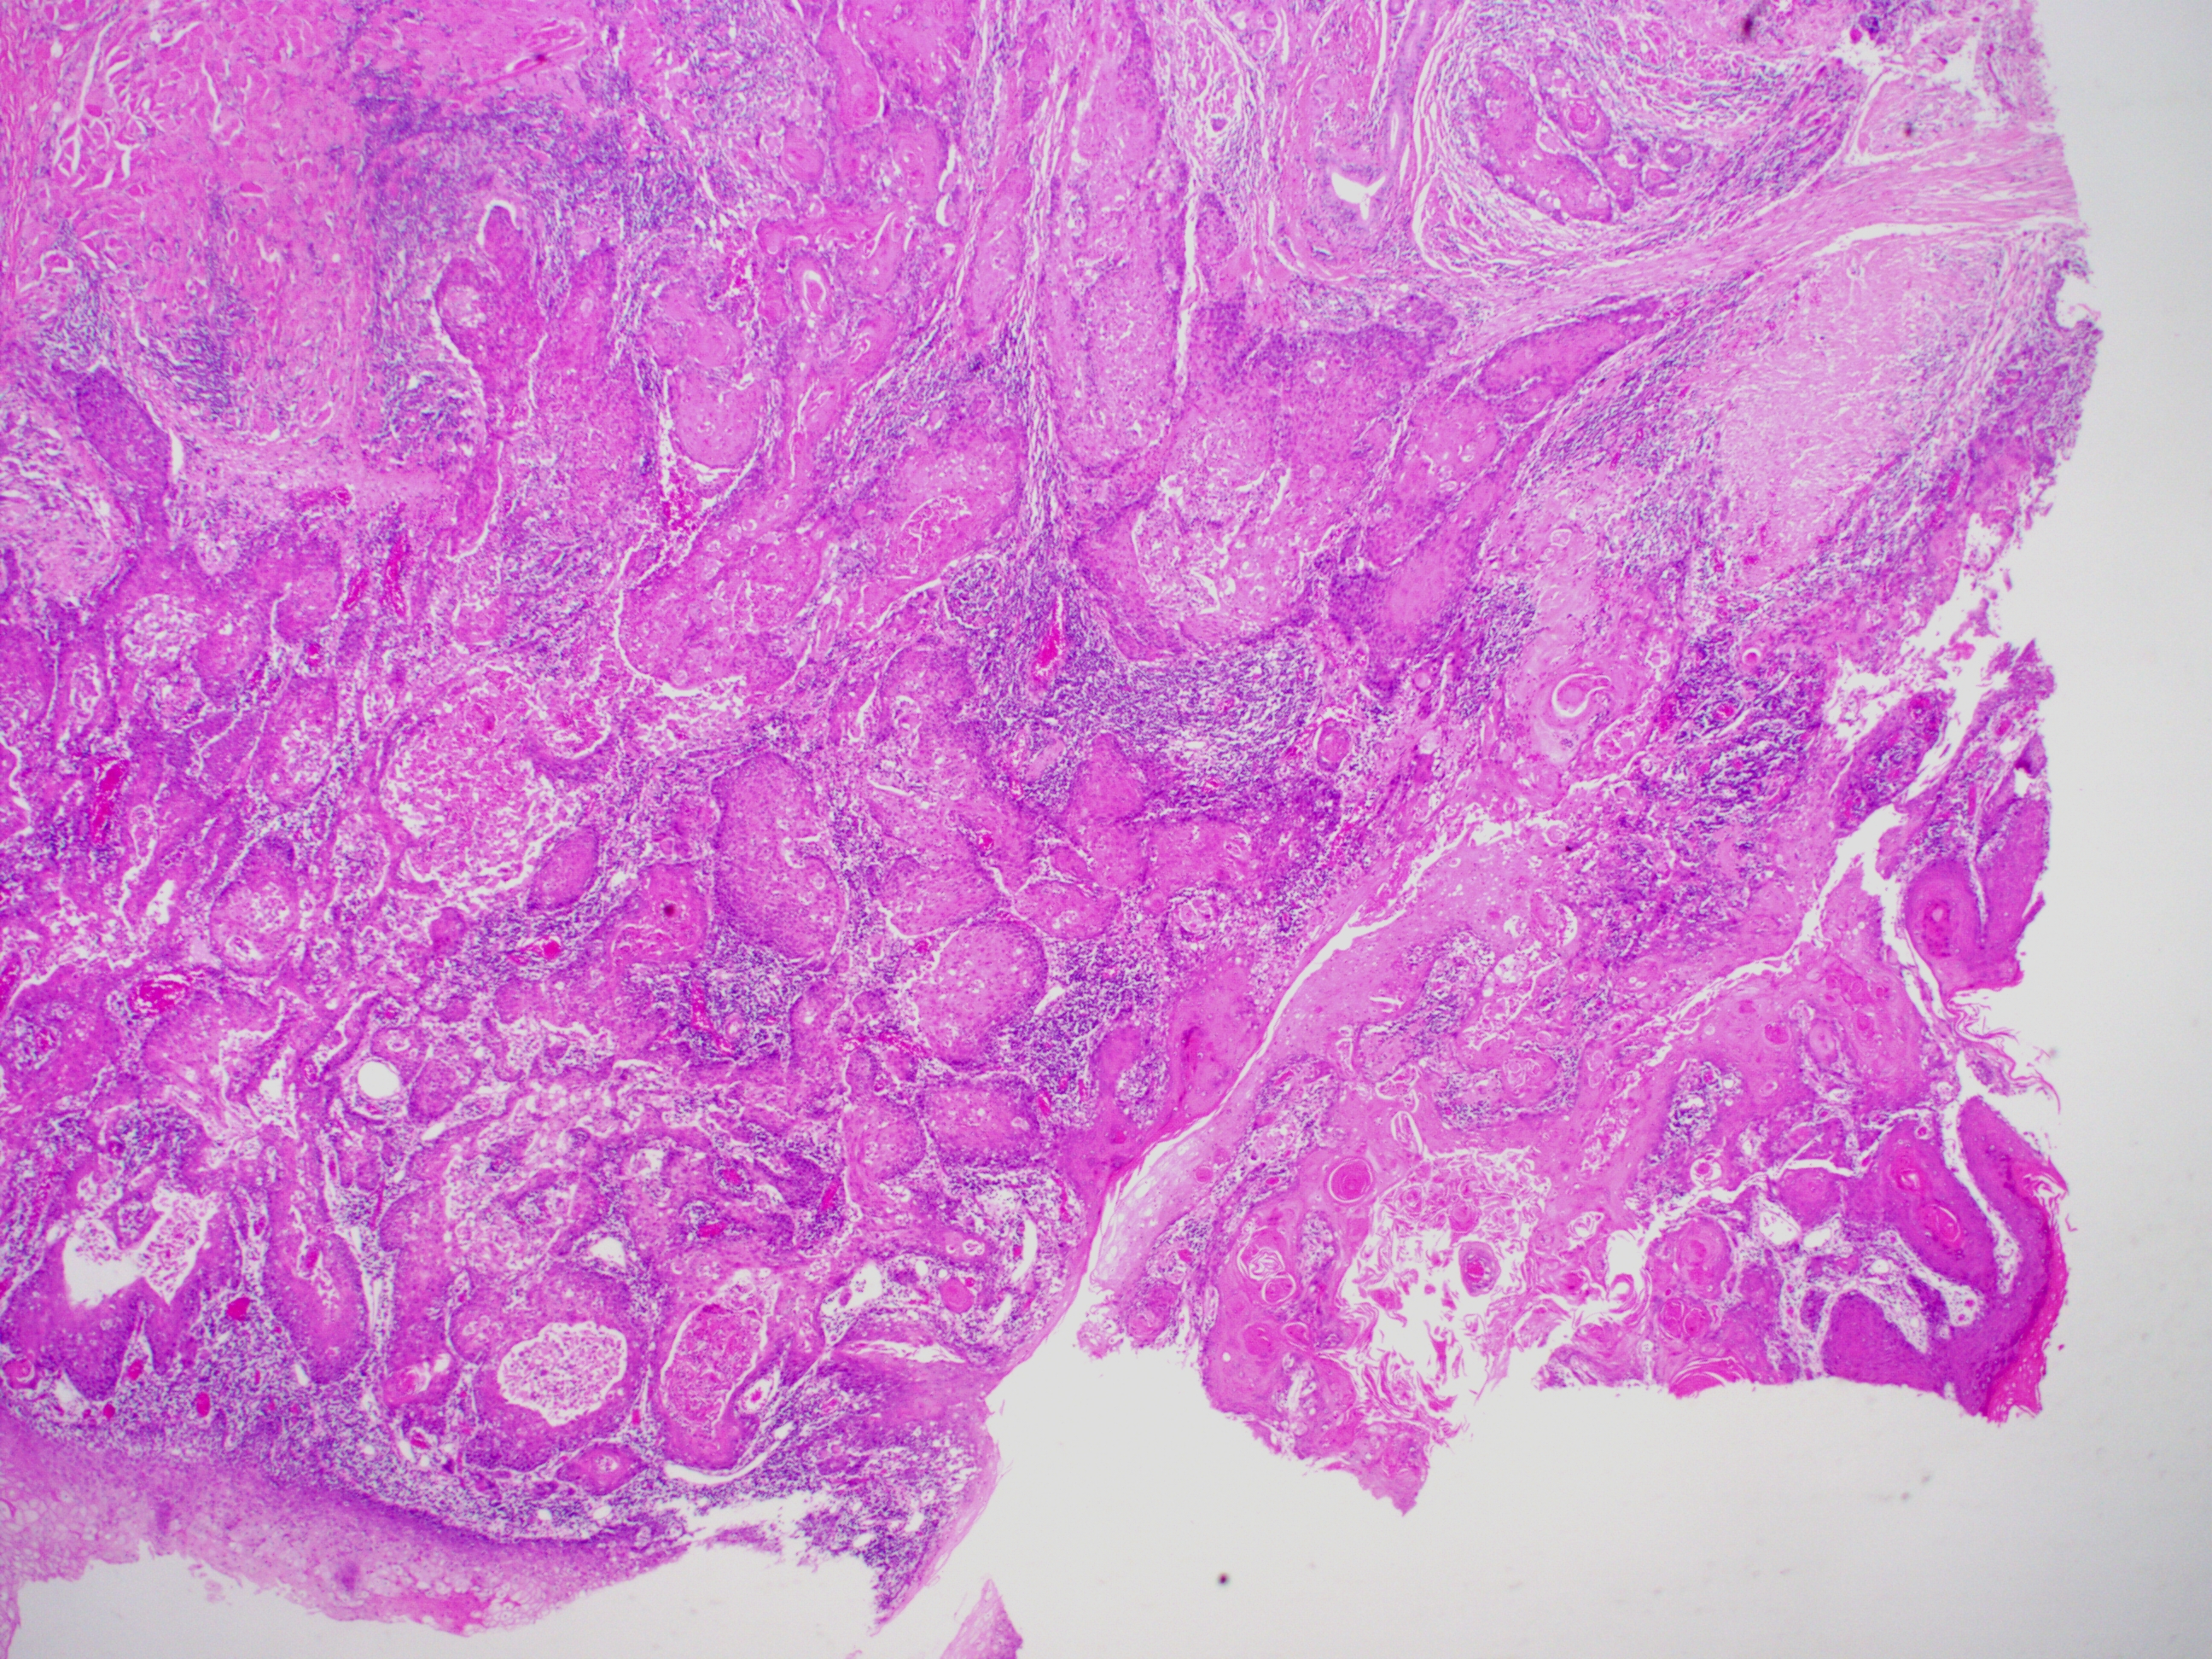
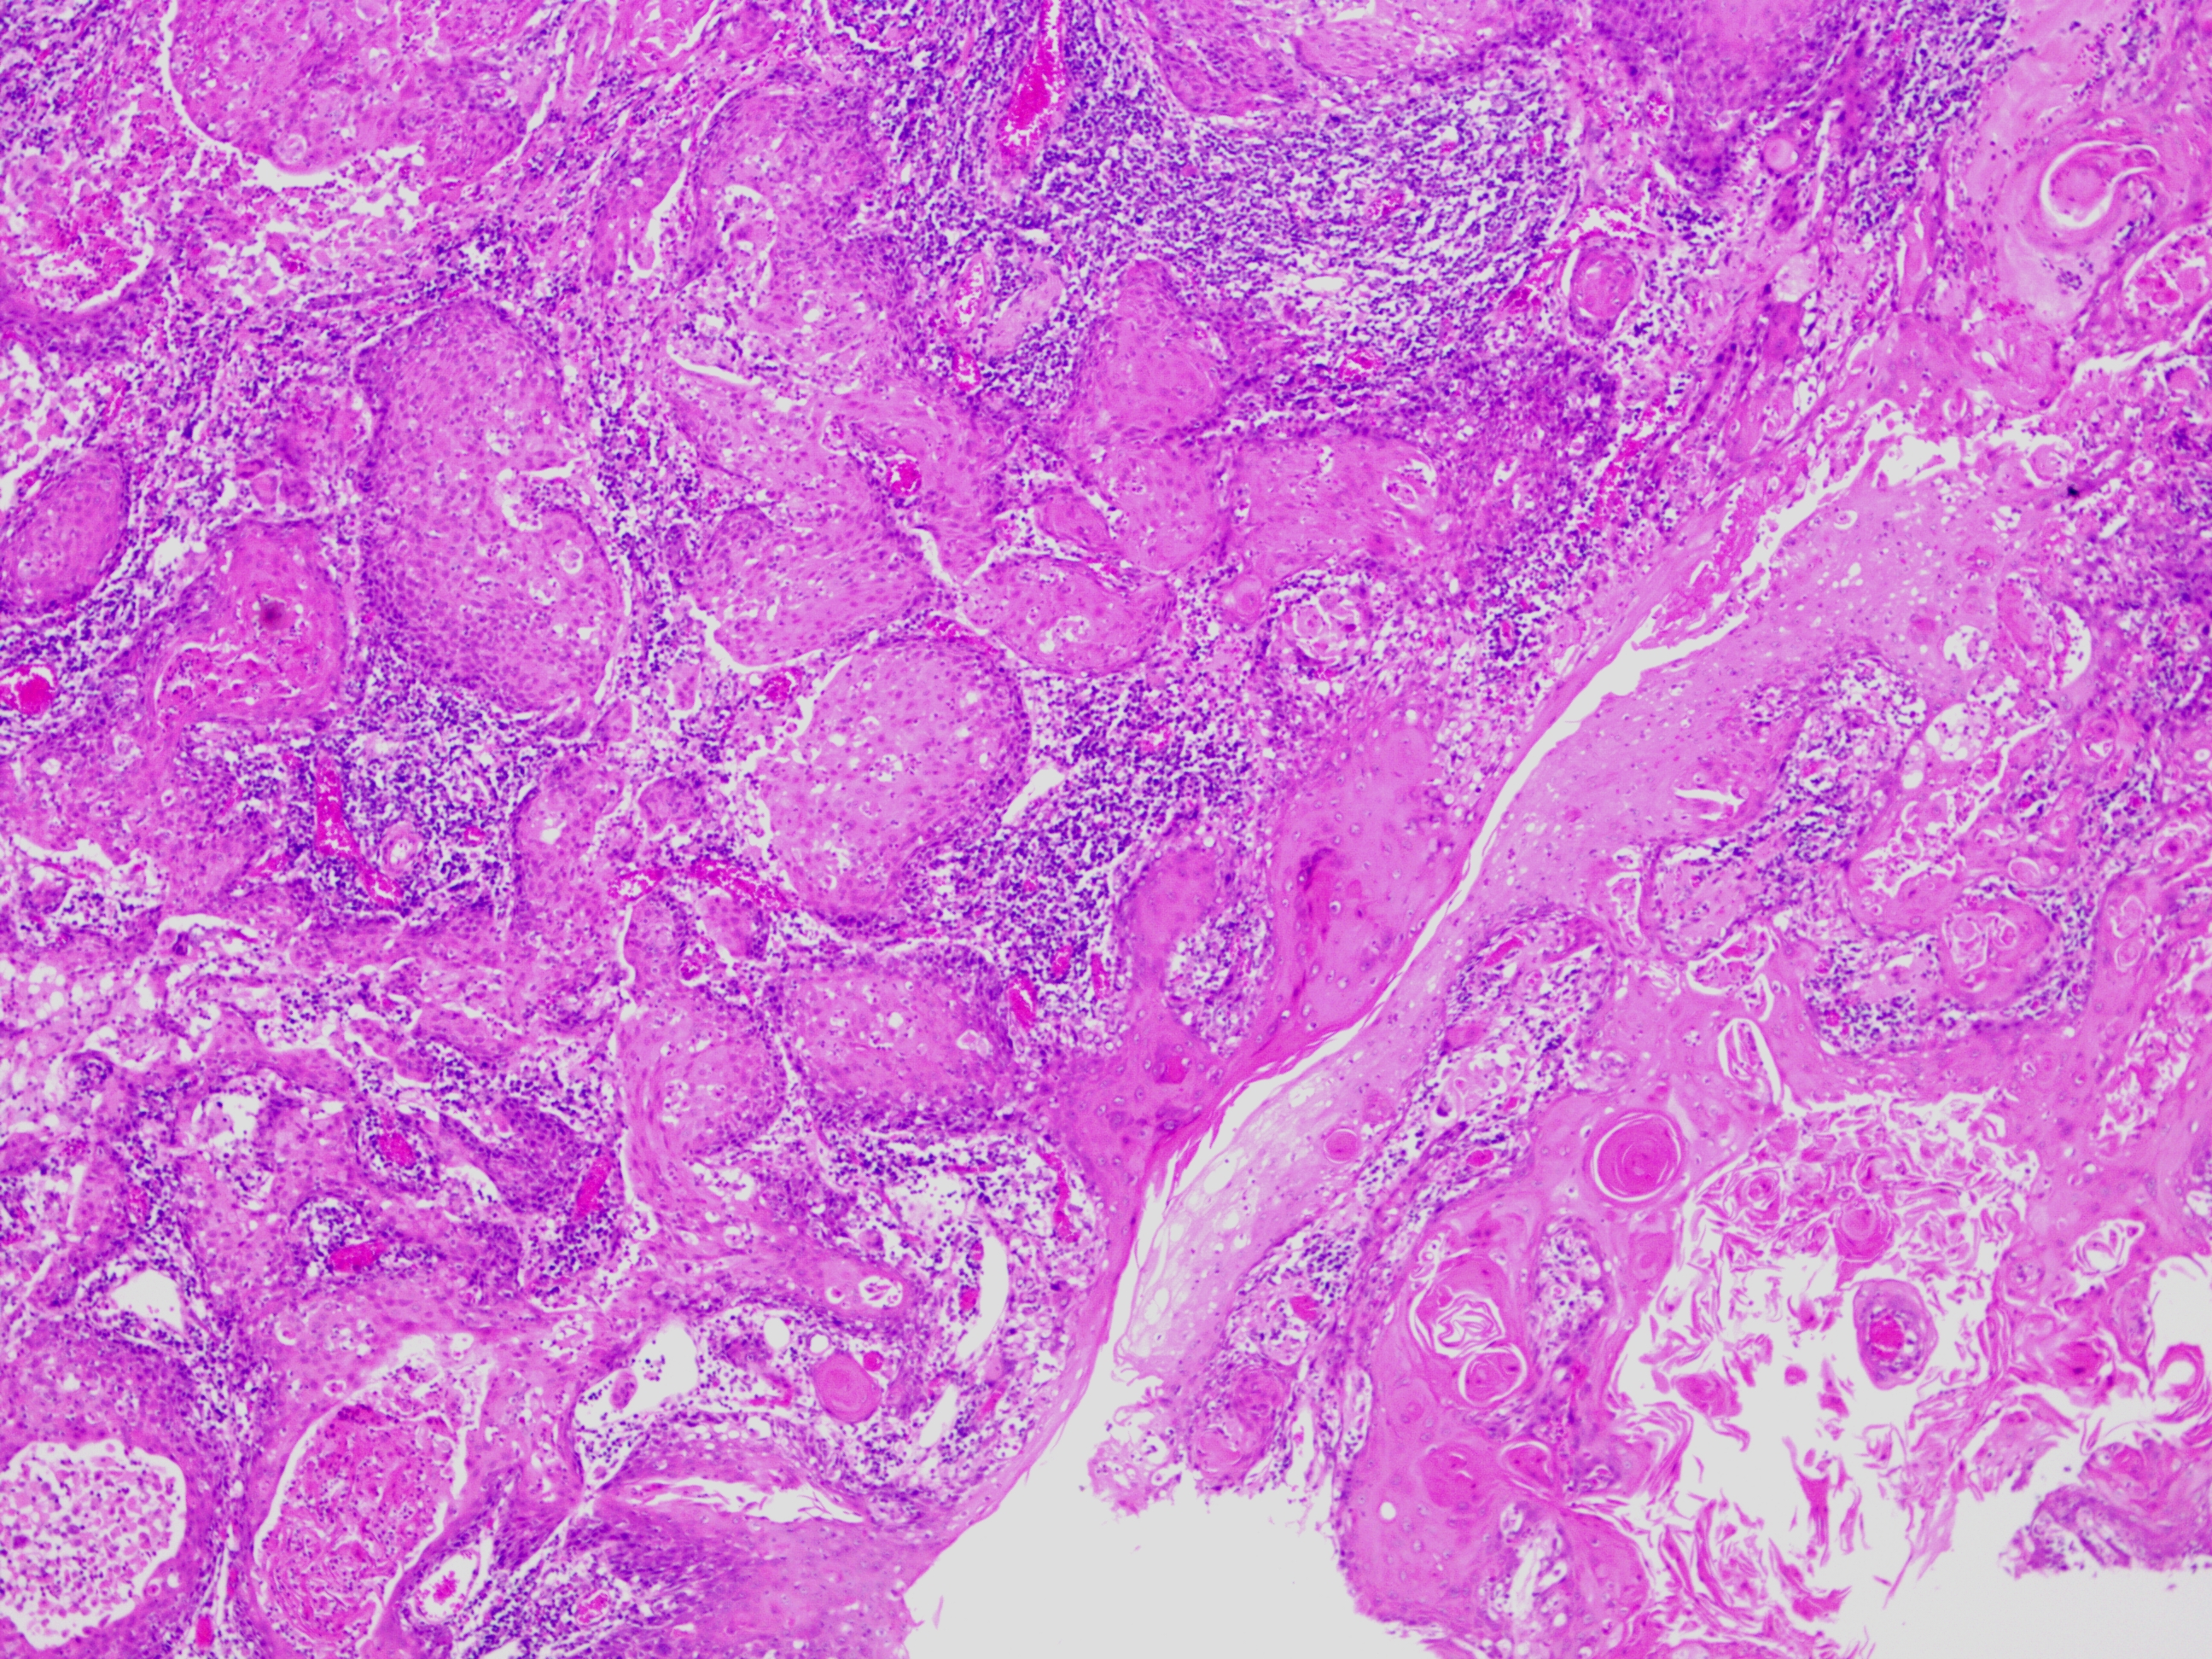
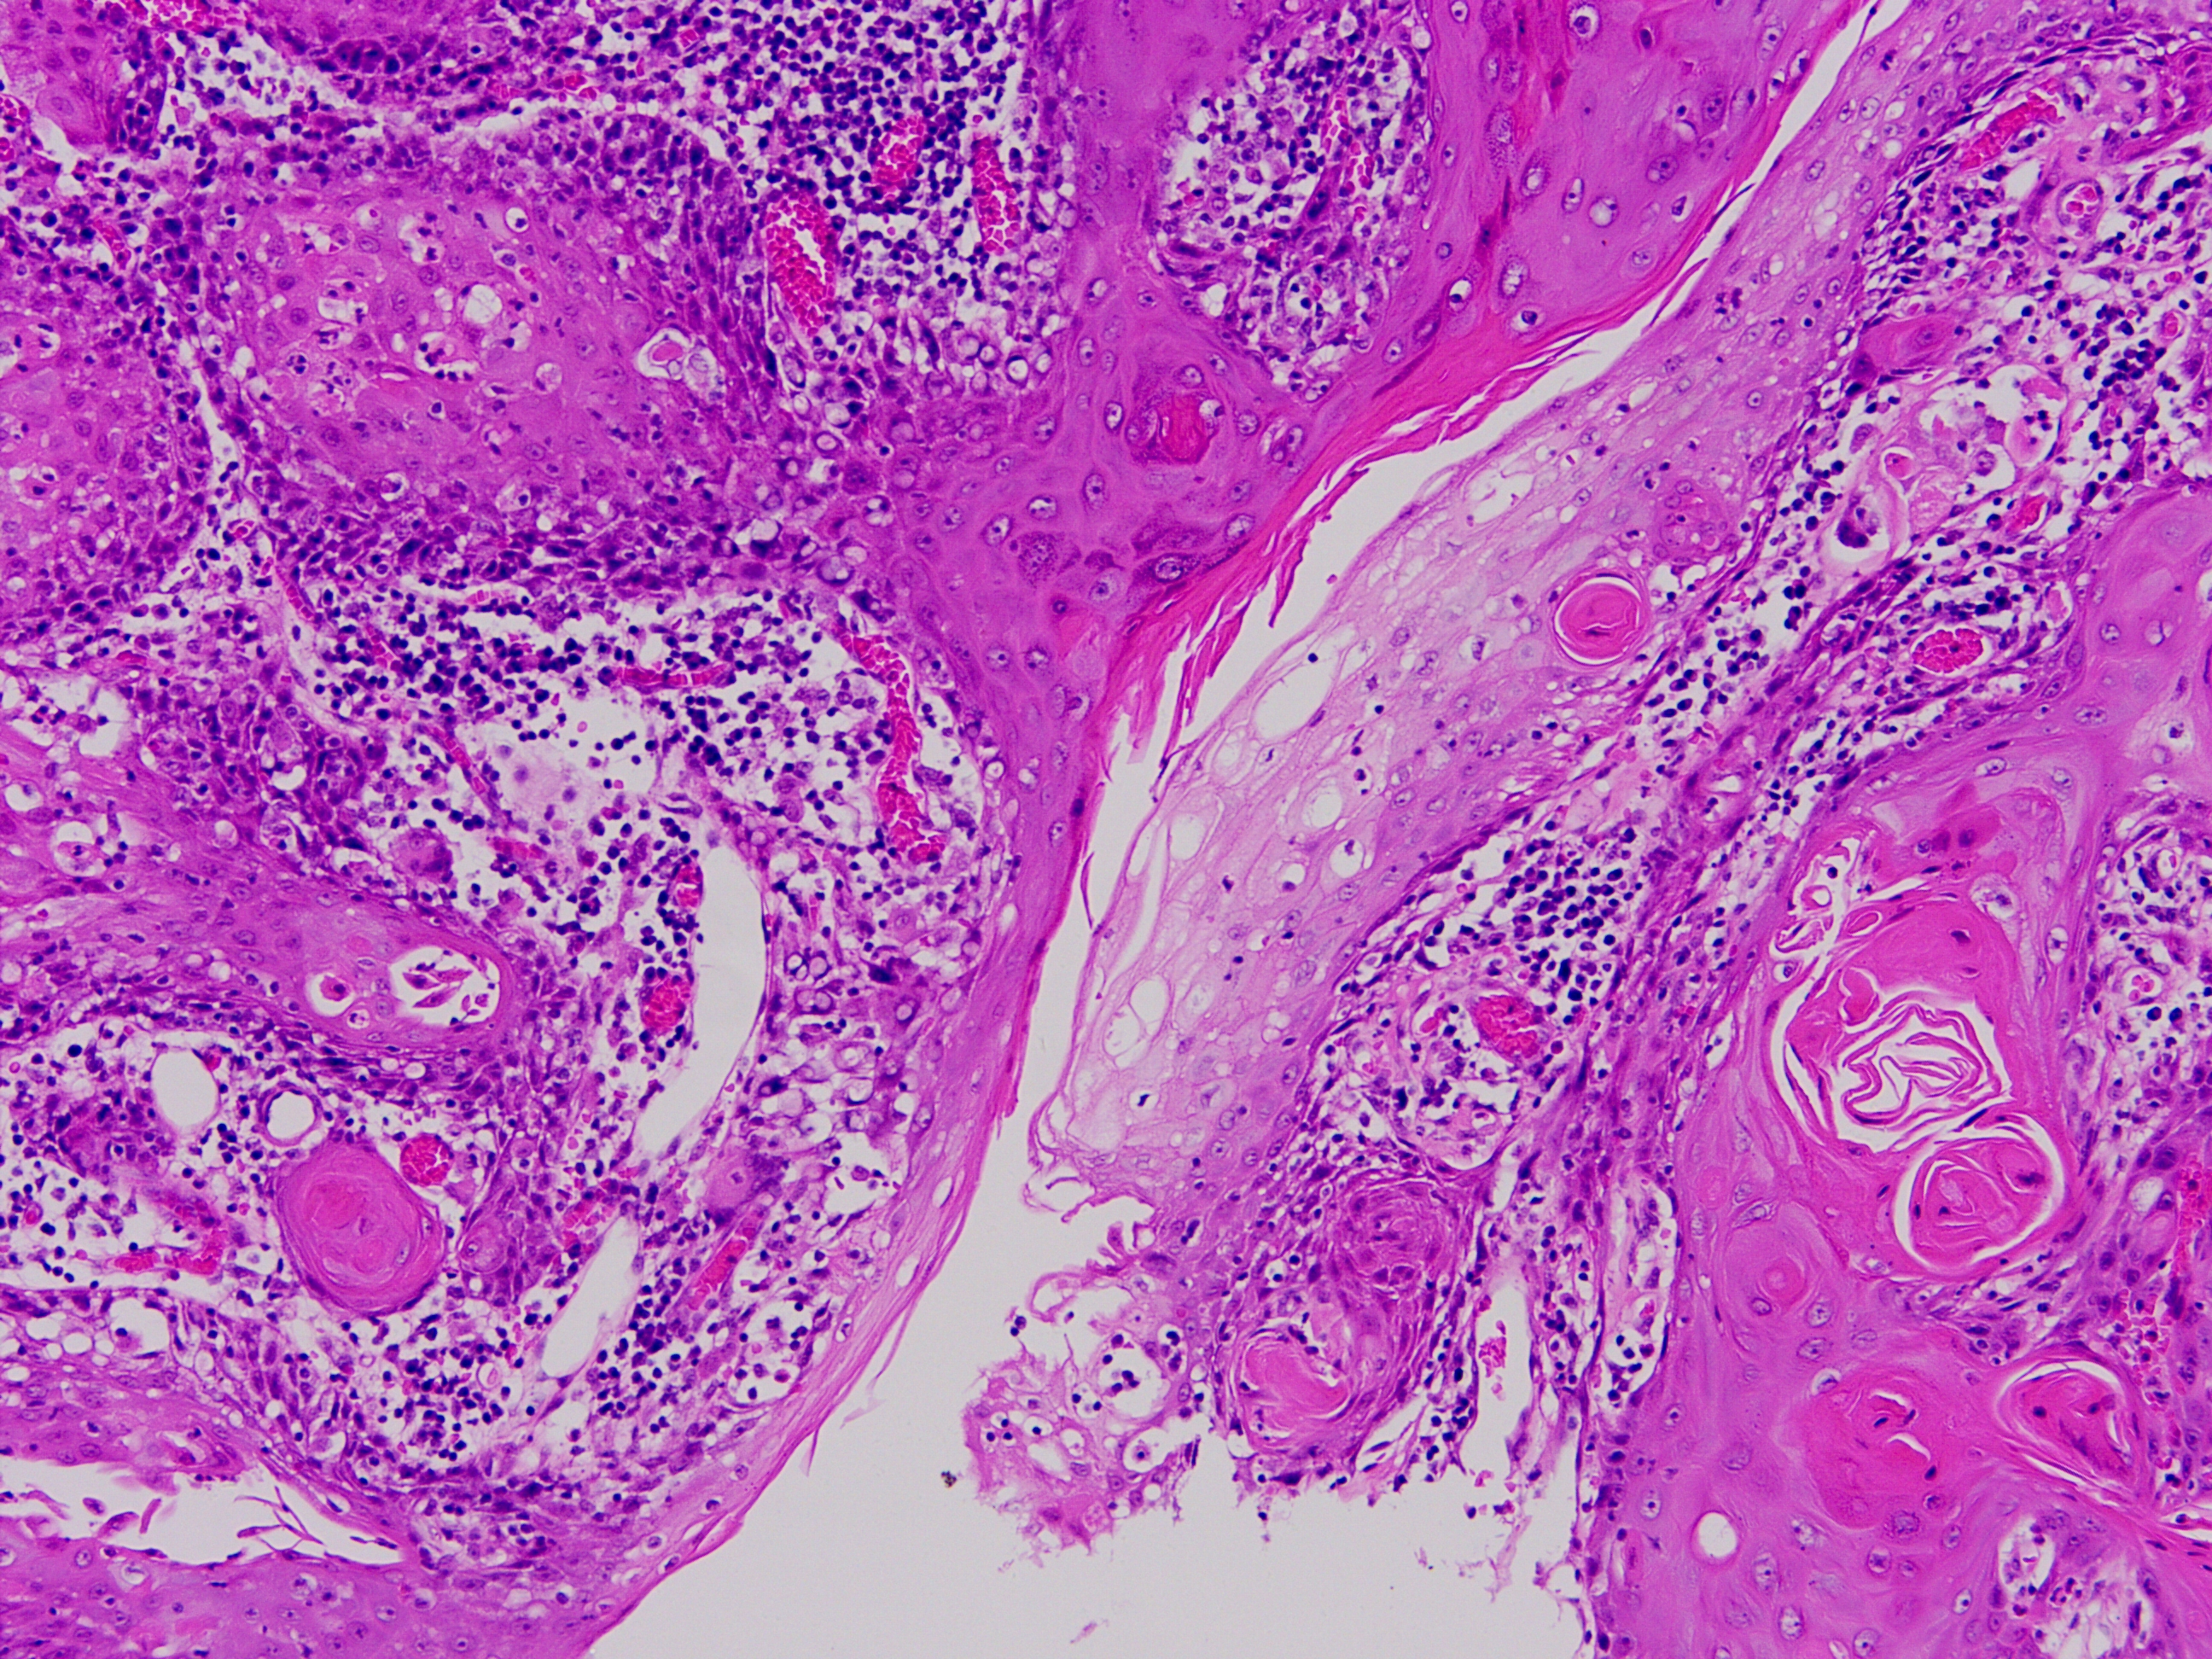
H&E-stained tissue from a patient who had surgery for a lesion of the buccal mucosa. The photos show the tumor at ×20, ×40 and ×100, in that order.
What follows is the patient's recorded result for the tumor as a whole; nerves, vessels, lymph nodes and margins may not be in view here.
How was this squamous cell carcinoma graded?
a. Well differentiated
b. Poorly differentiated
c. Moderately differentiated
Moderately differentiated (option c).
Recorded findings include metastasis to head and neck lymph nodes. No evidence of vascular invasion or perineural invasion is recorded. The resection margin was recorded as negative.